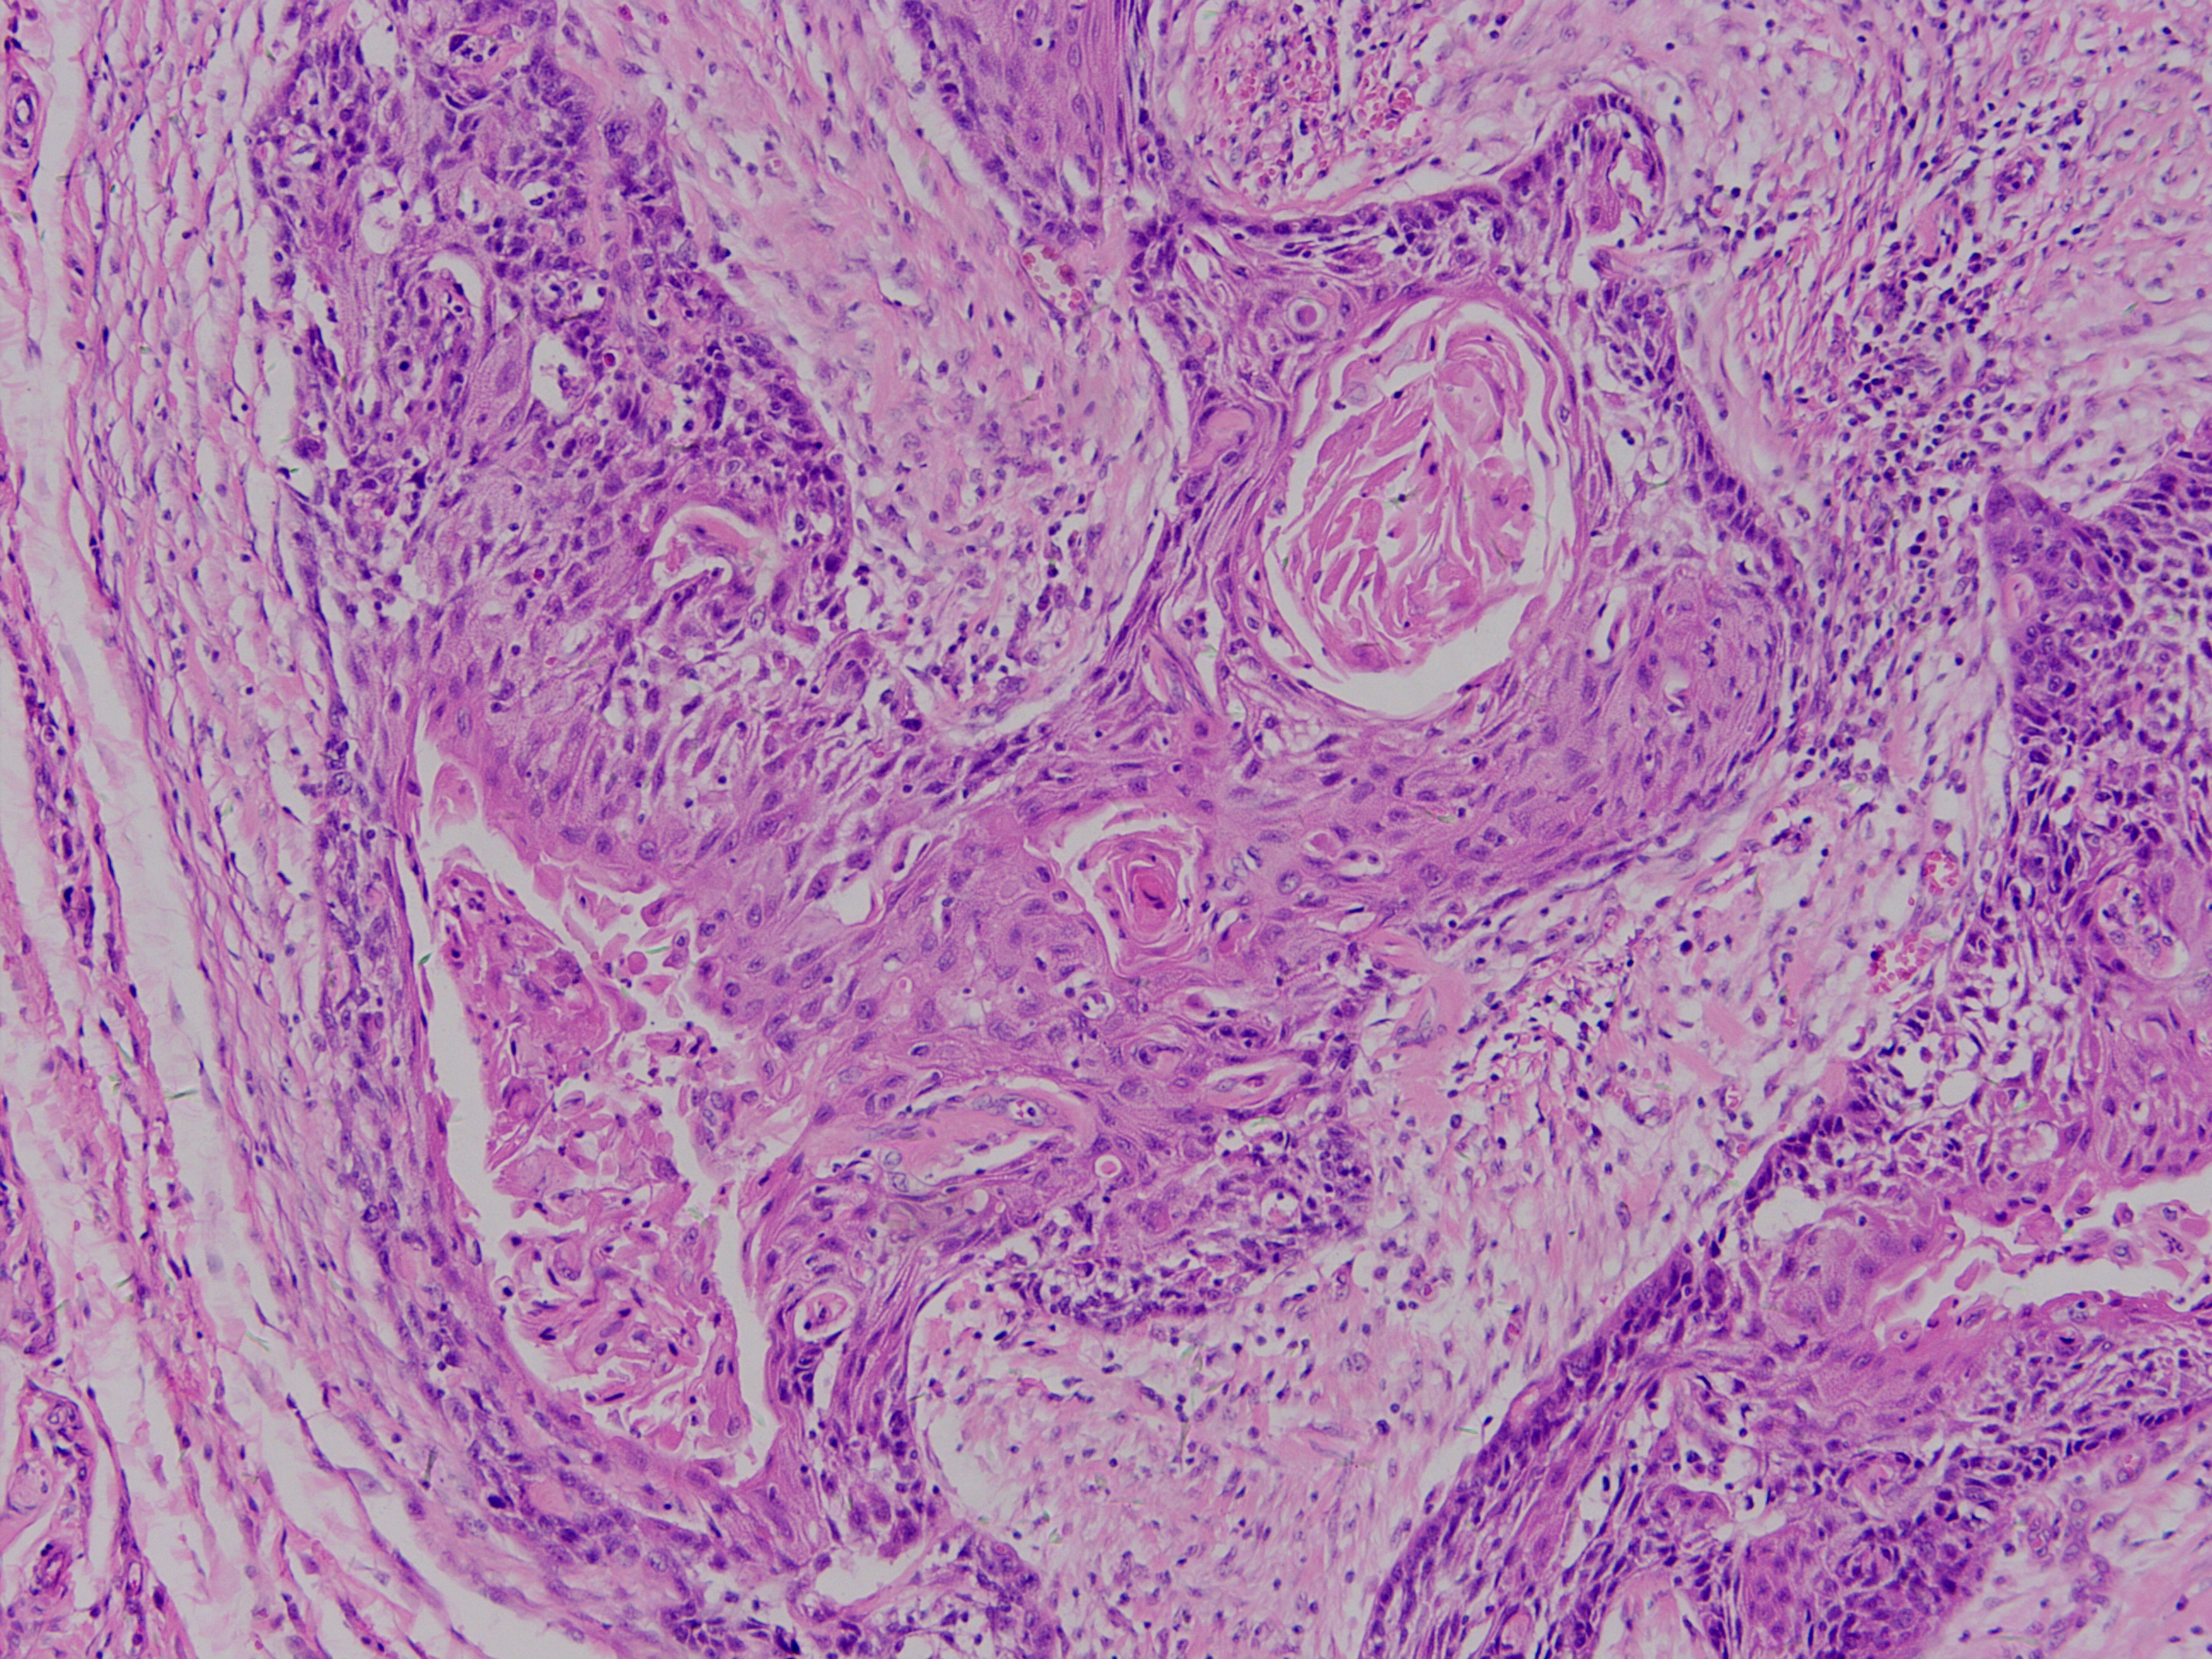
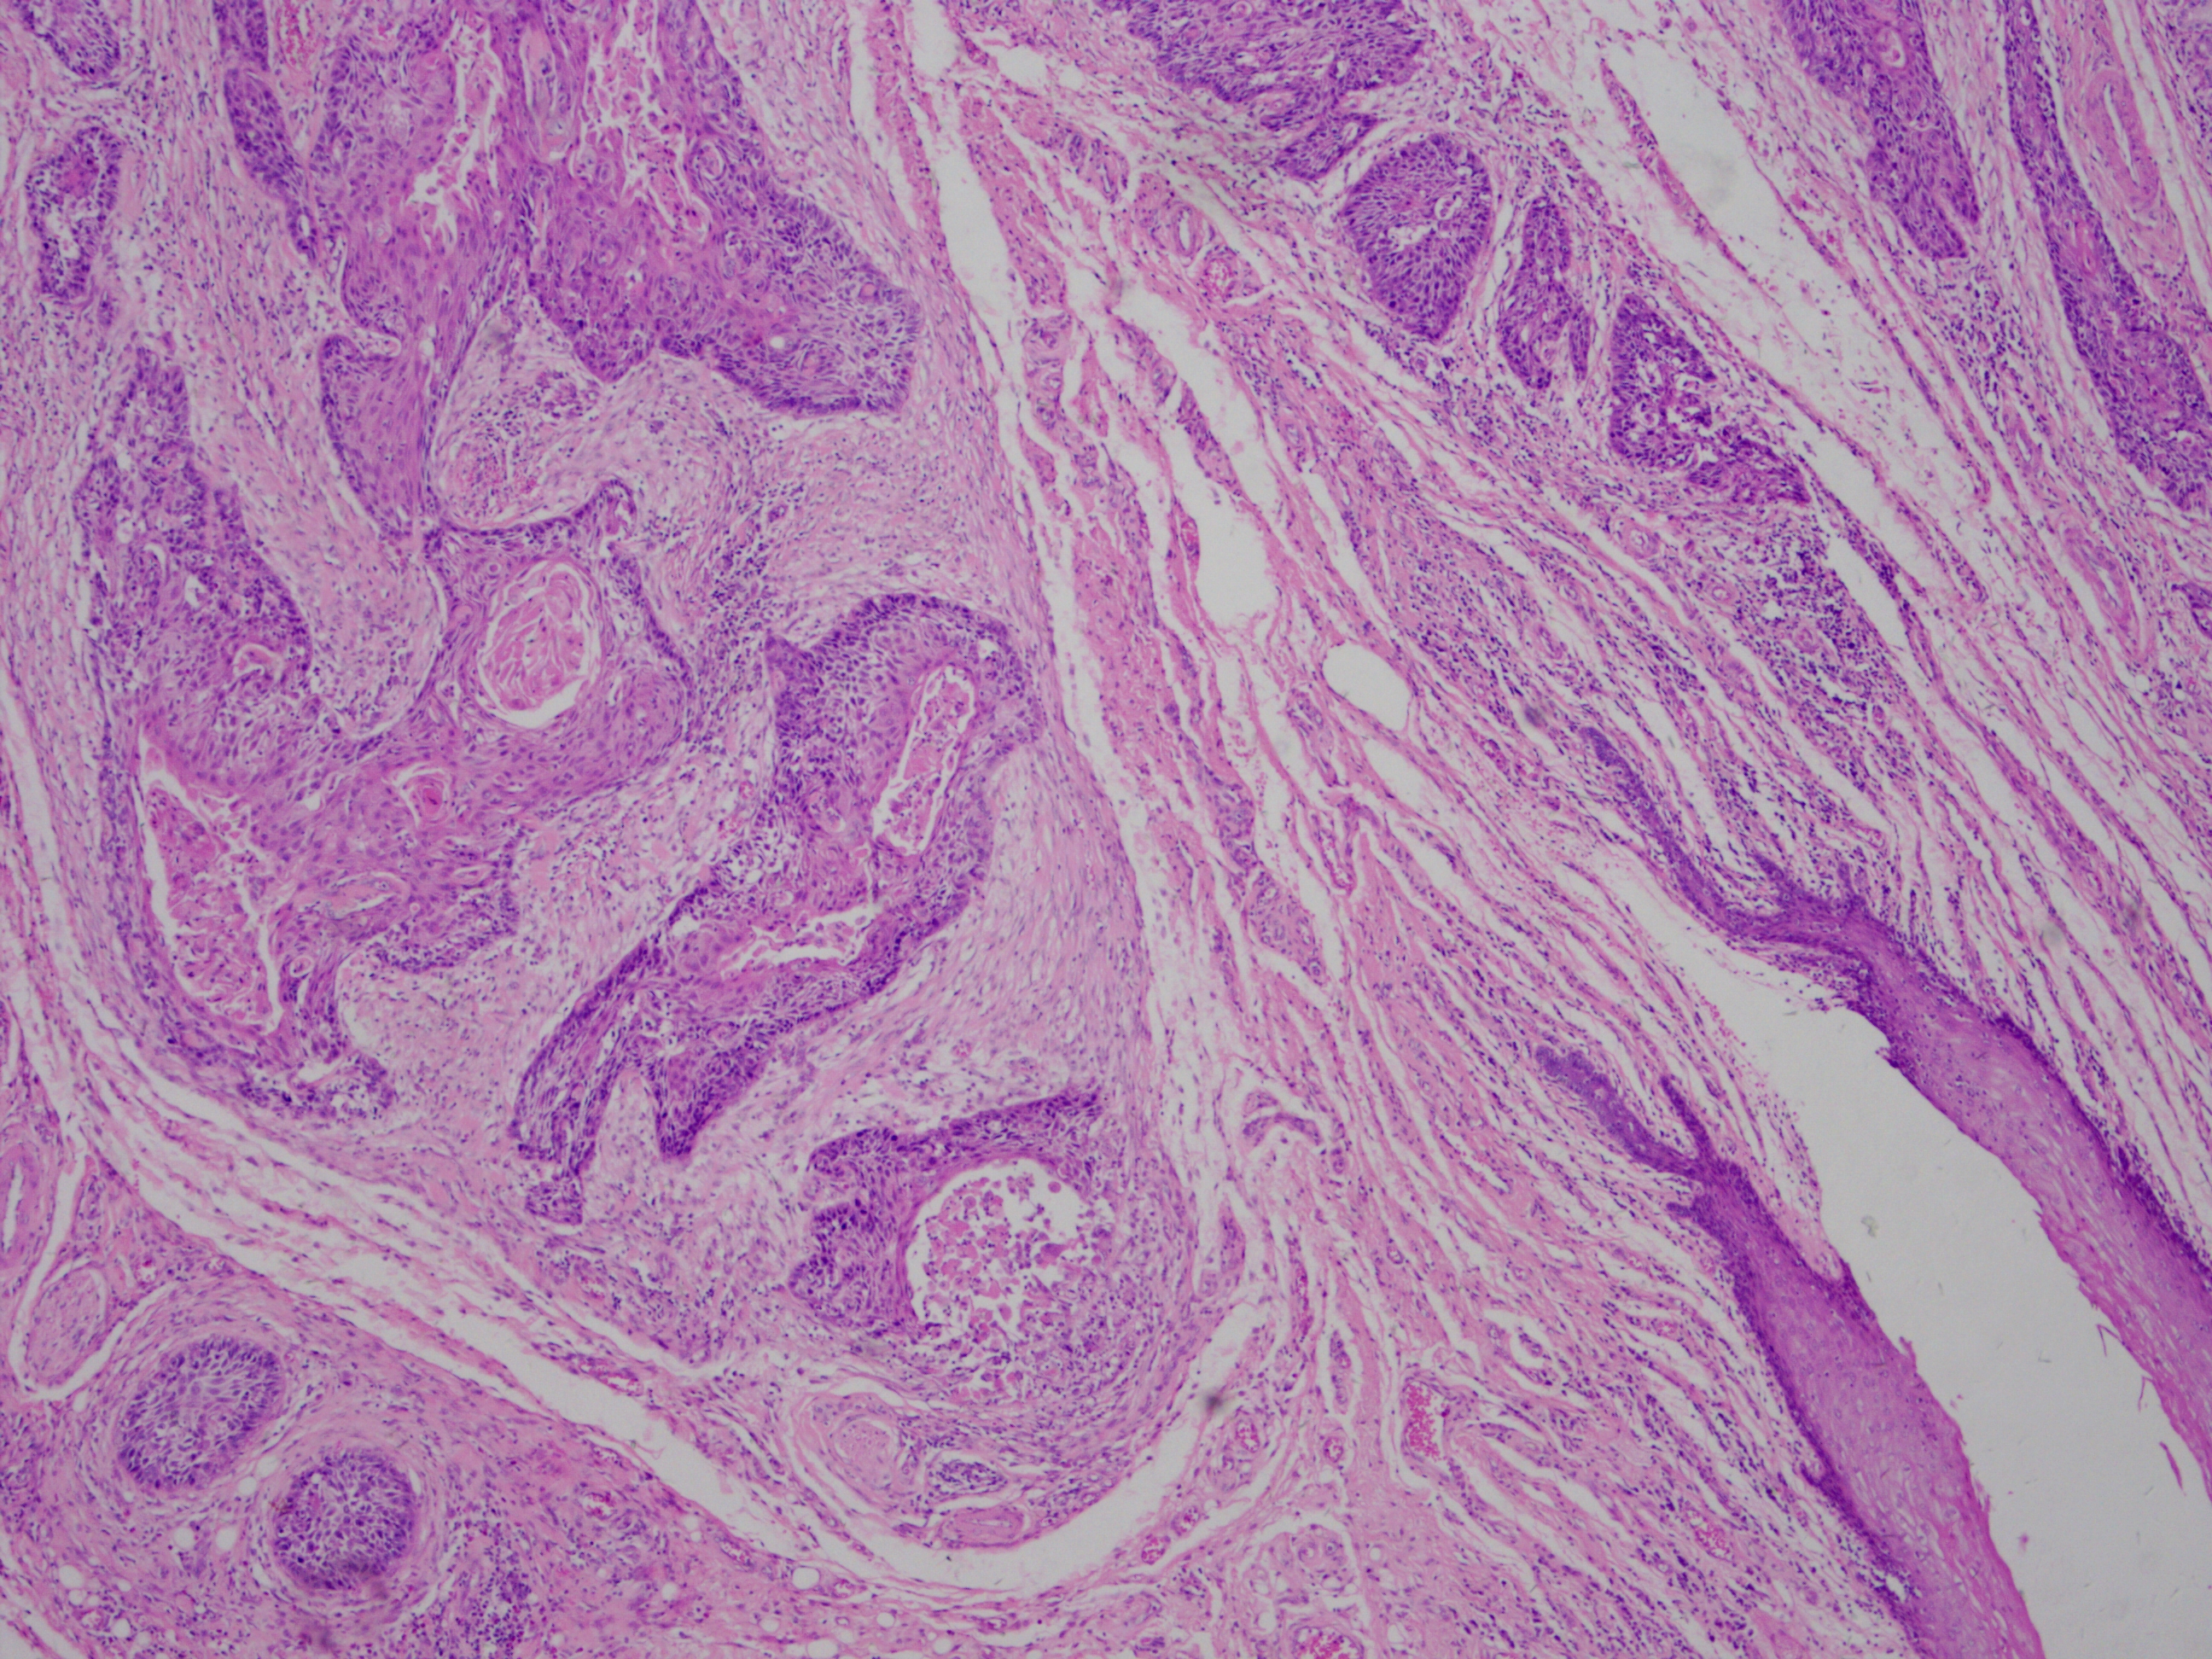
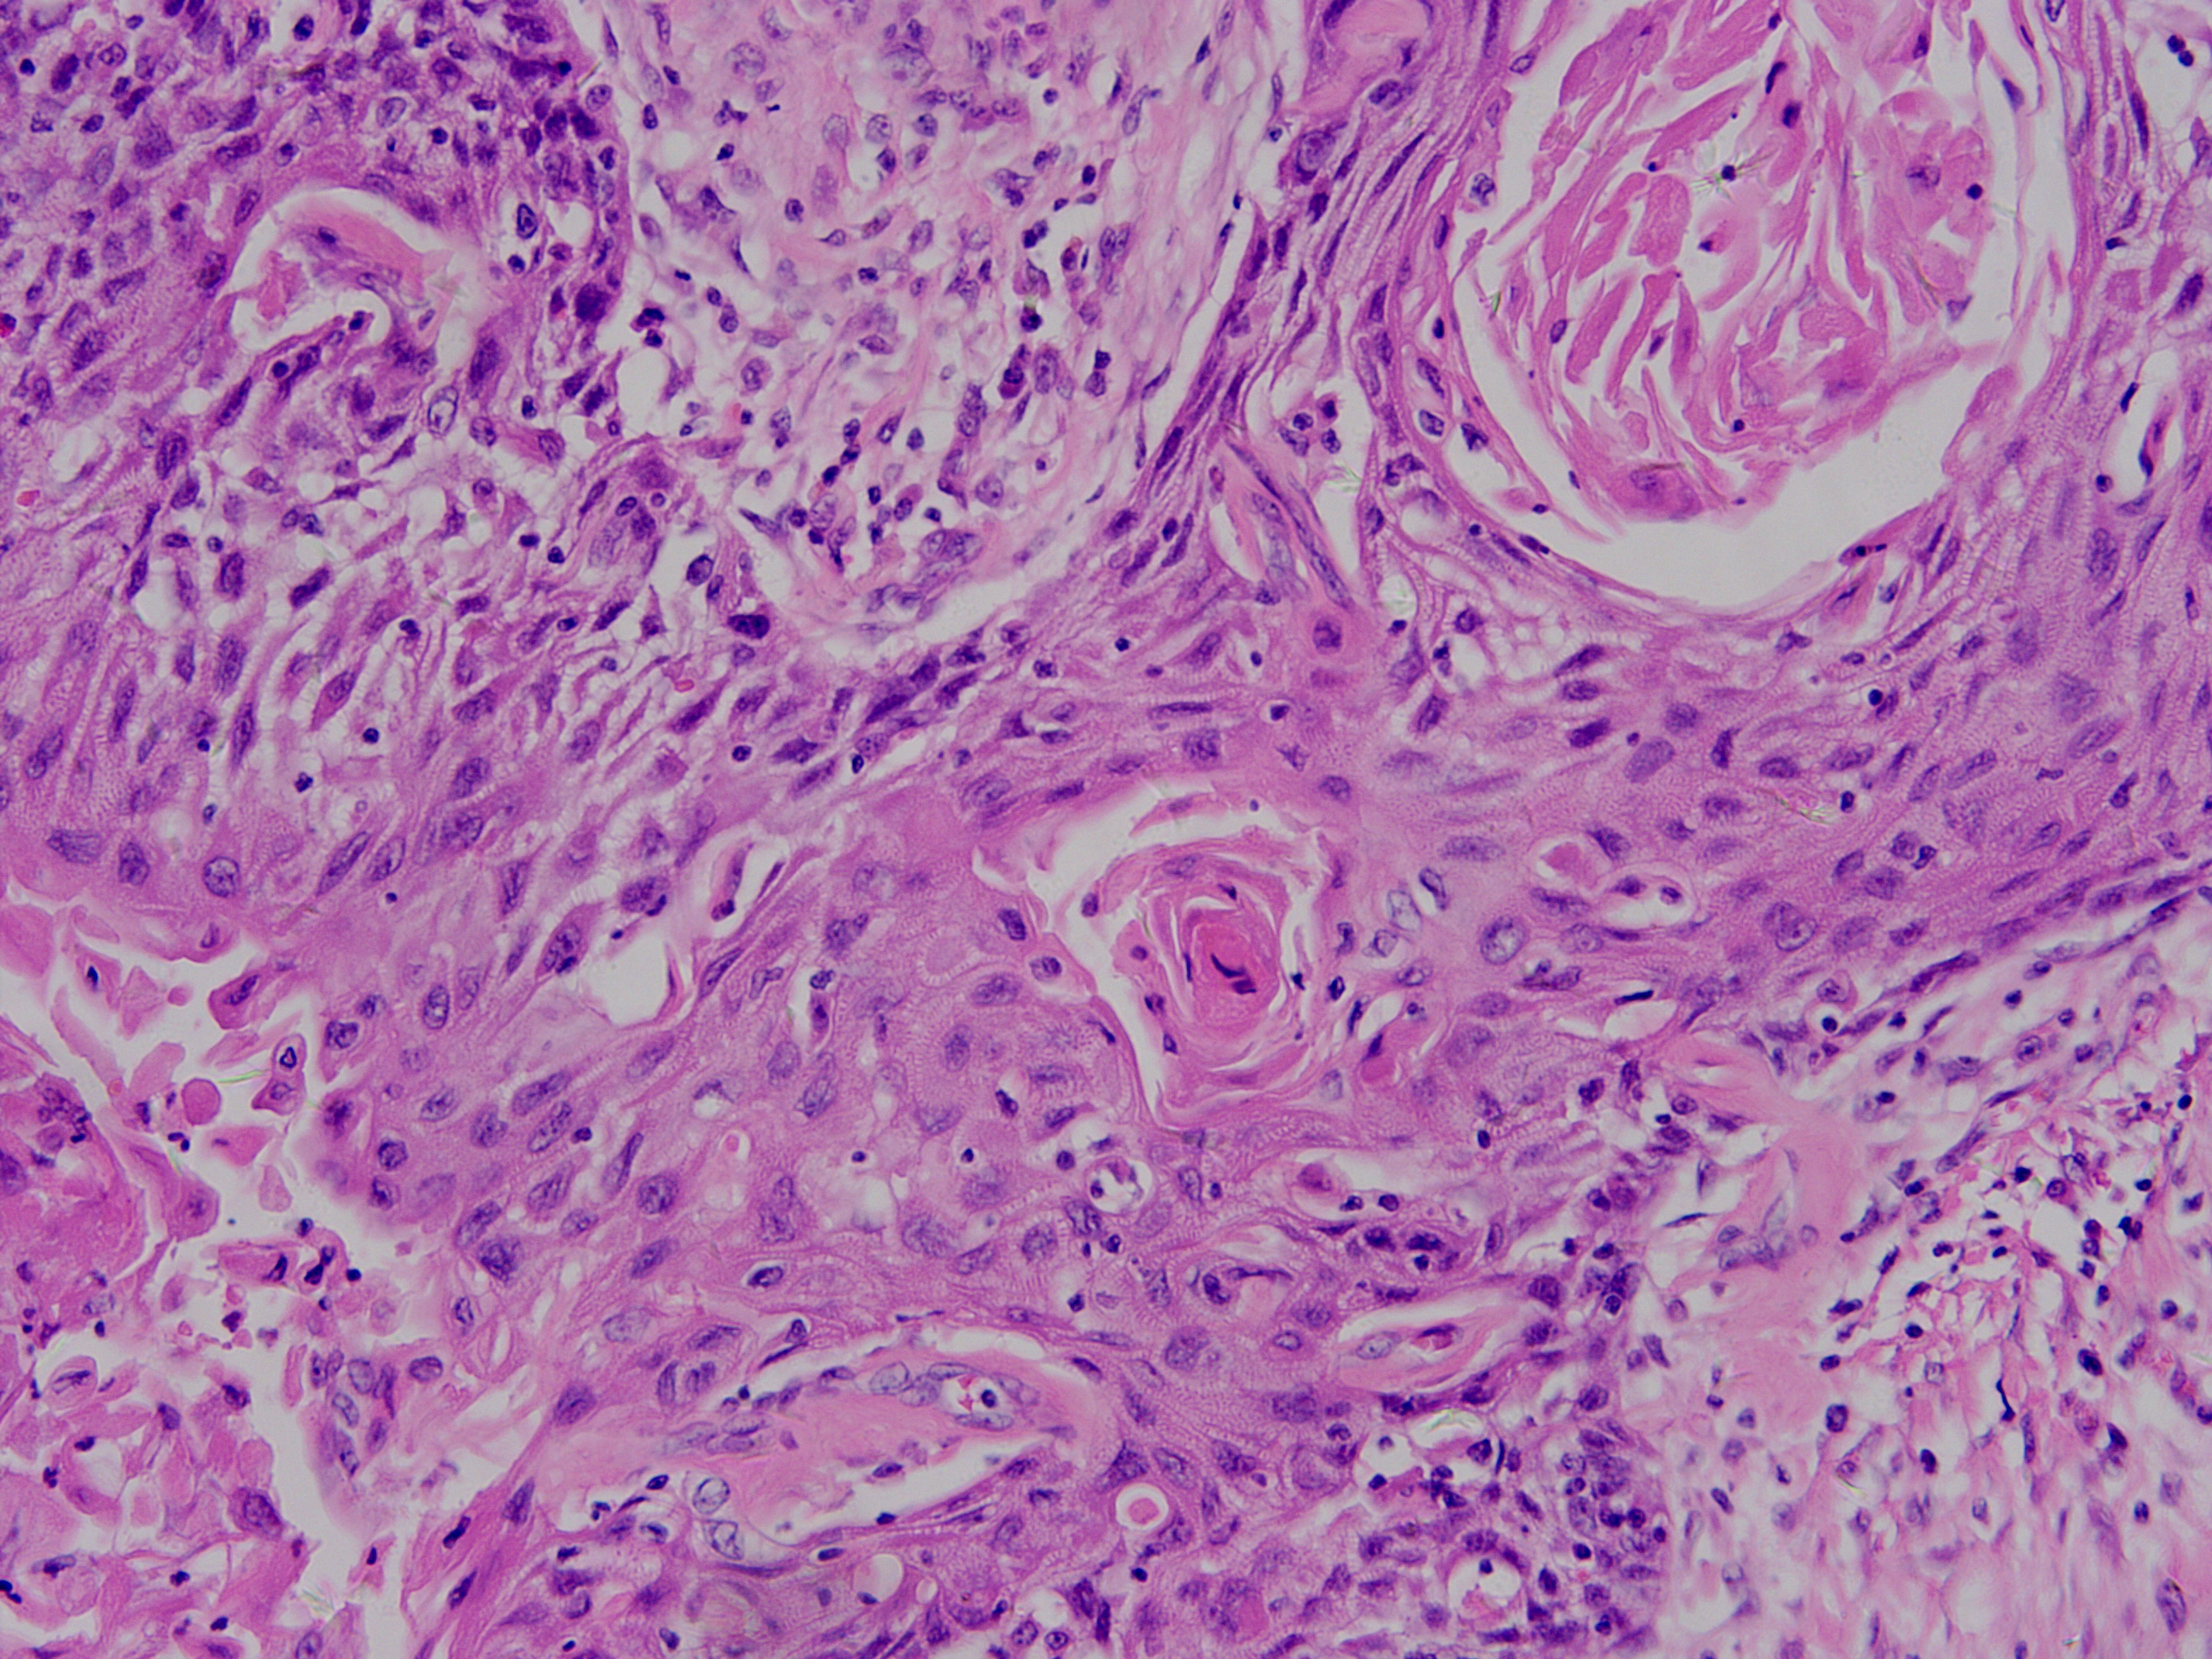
Paraffin section from the gingiva or jaw, H&E: three views of one area from the lesion at ×100, ×40 and ×200, in that order.
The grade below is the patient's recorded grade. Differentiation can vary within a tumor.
The patient's tumor was reported as moderately differentiated squamous cell carcinoma (G2).